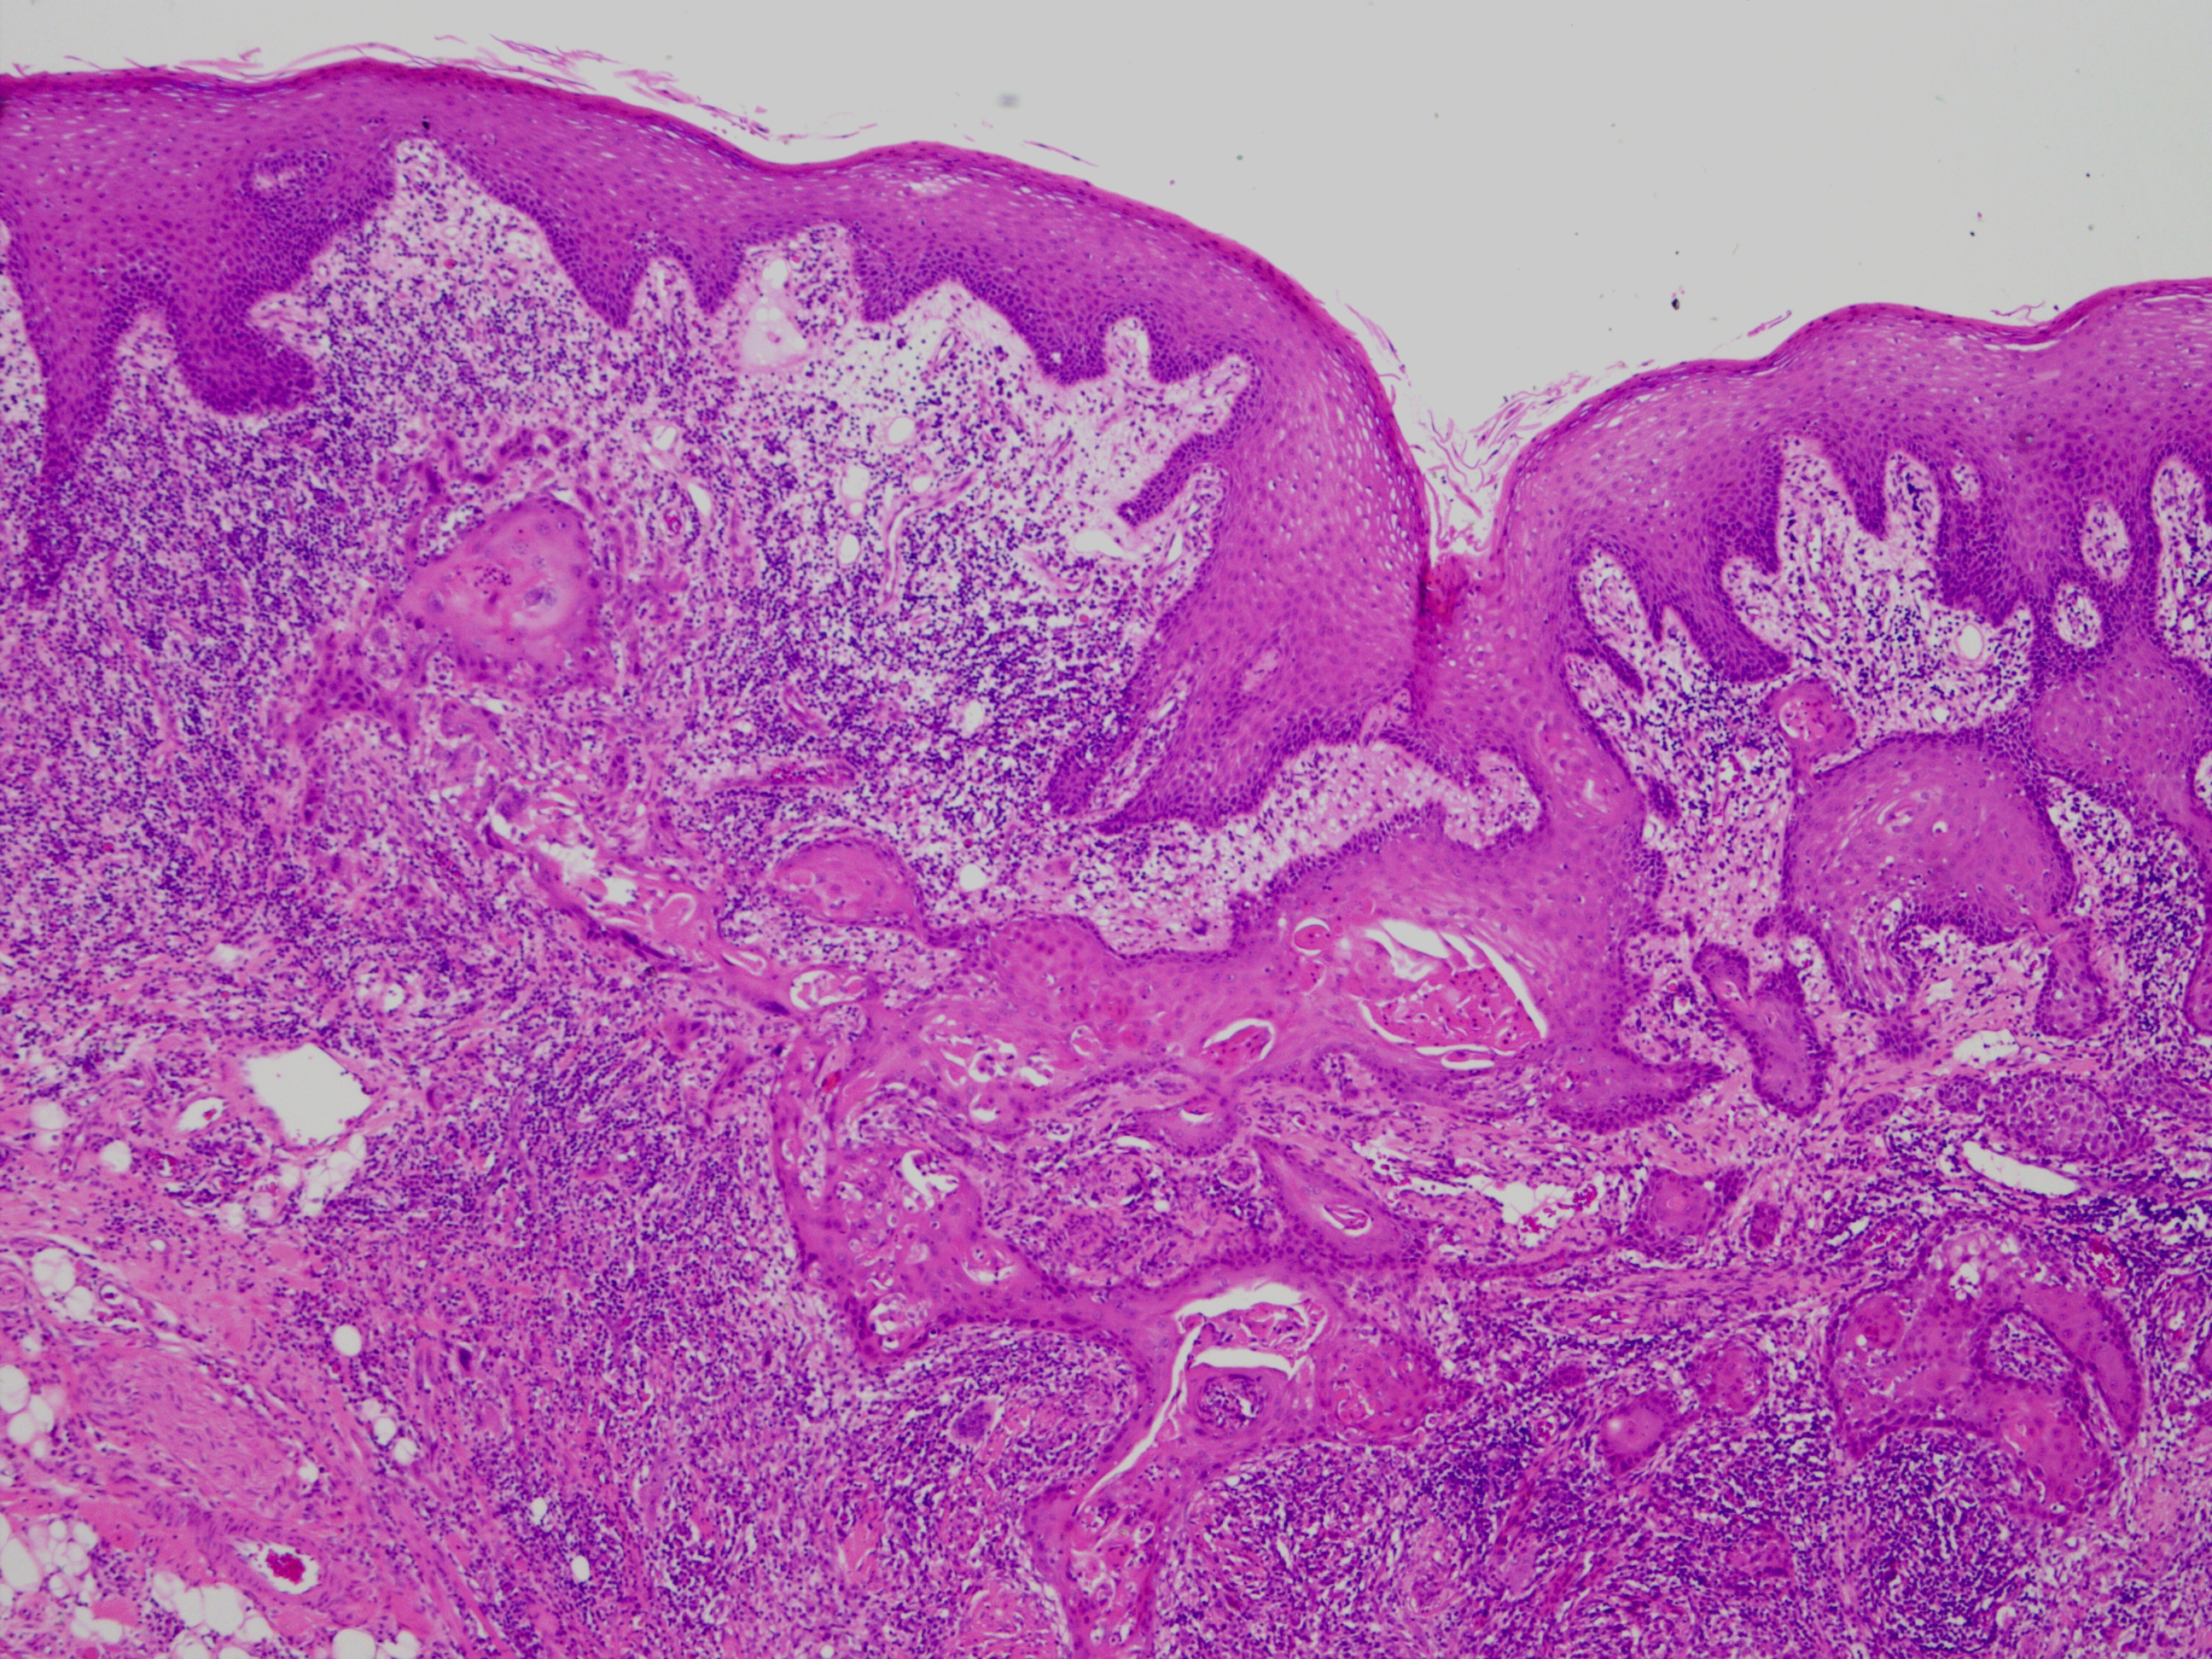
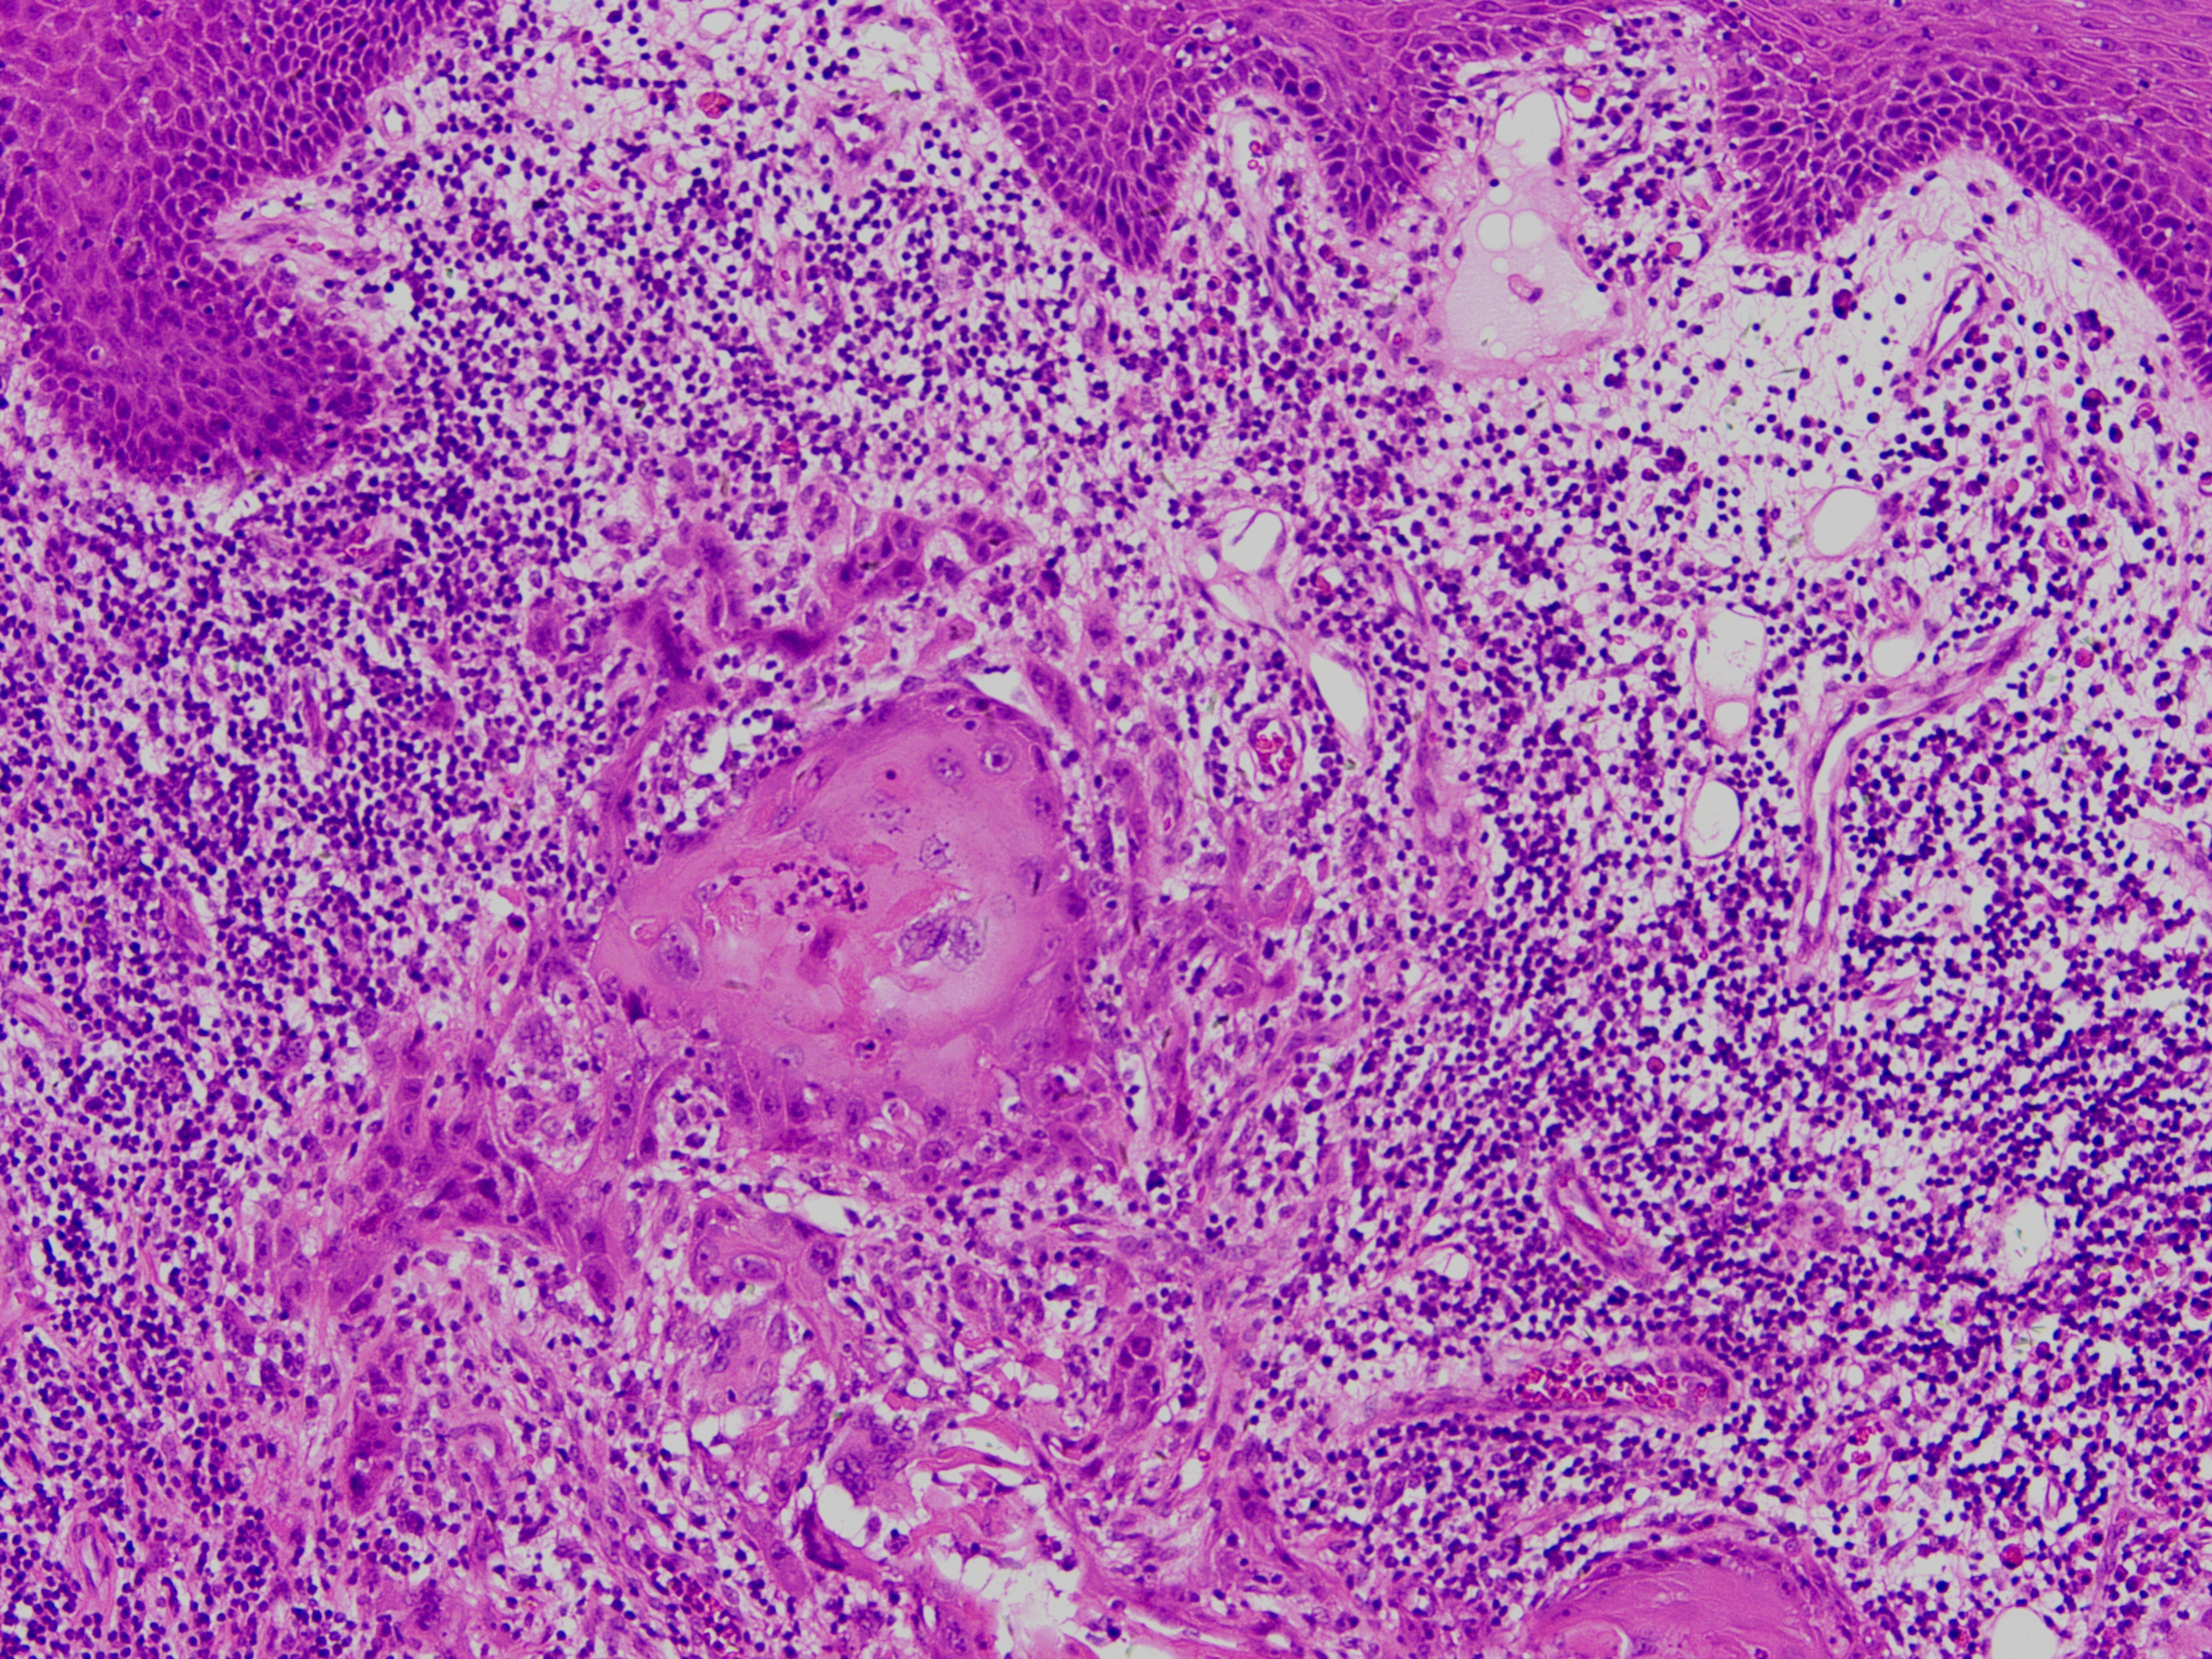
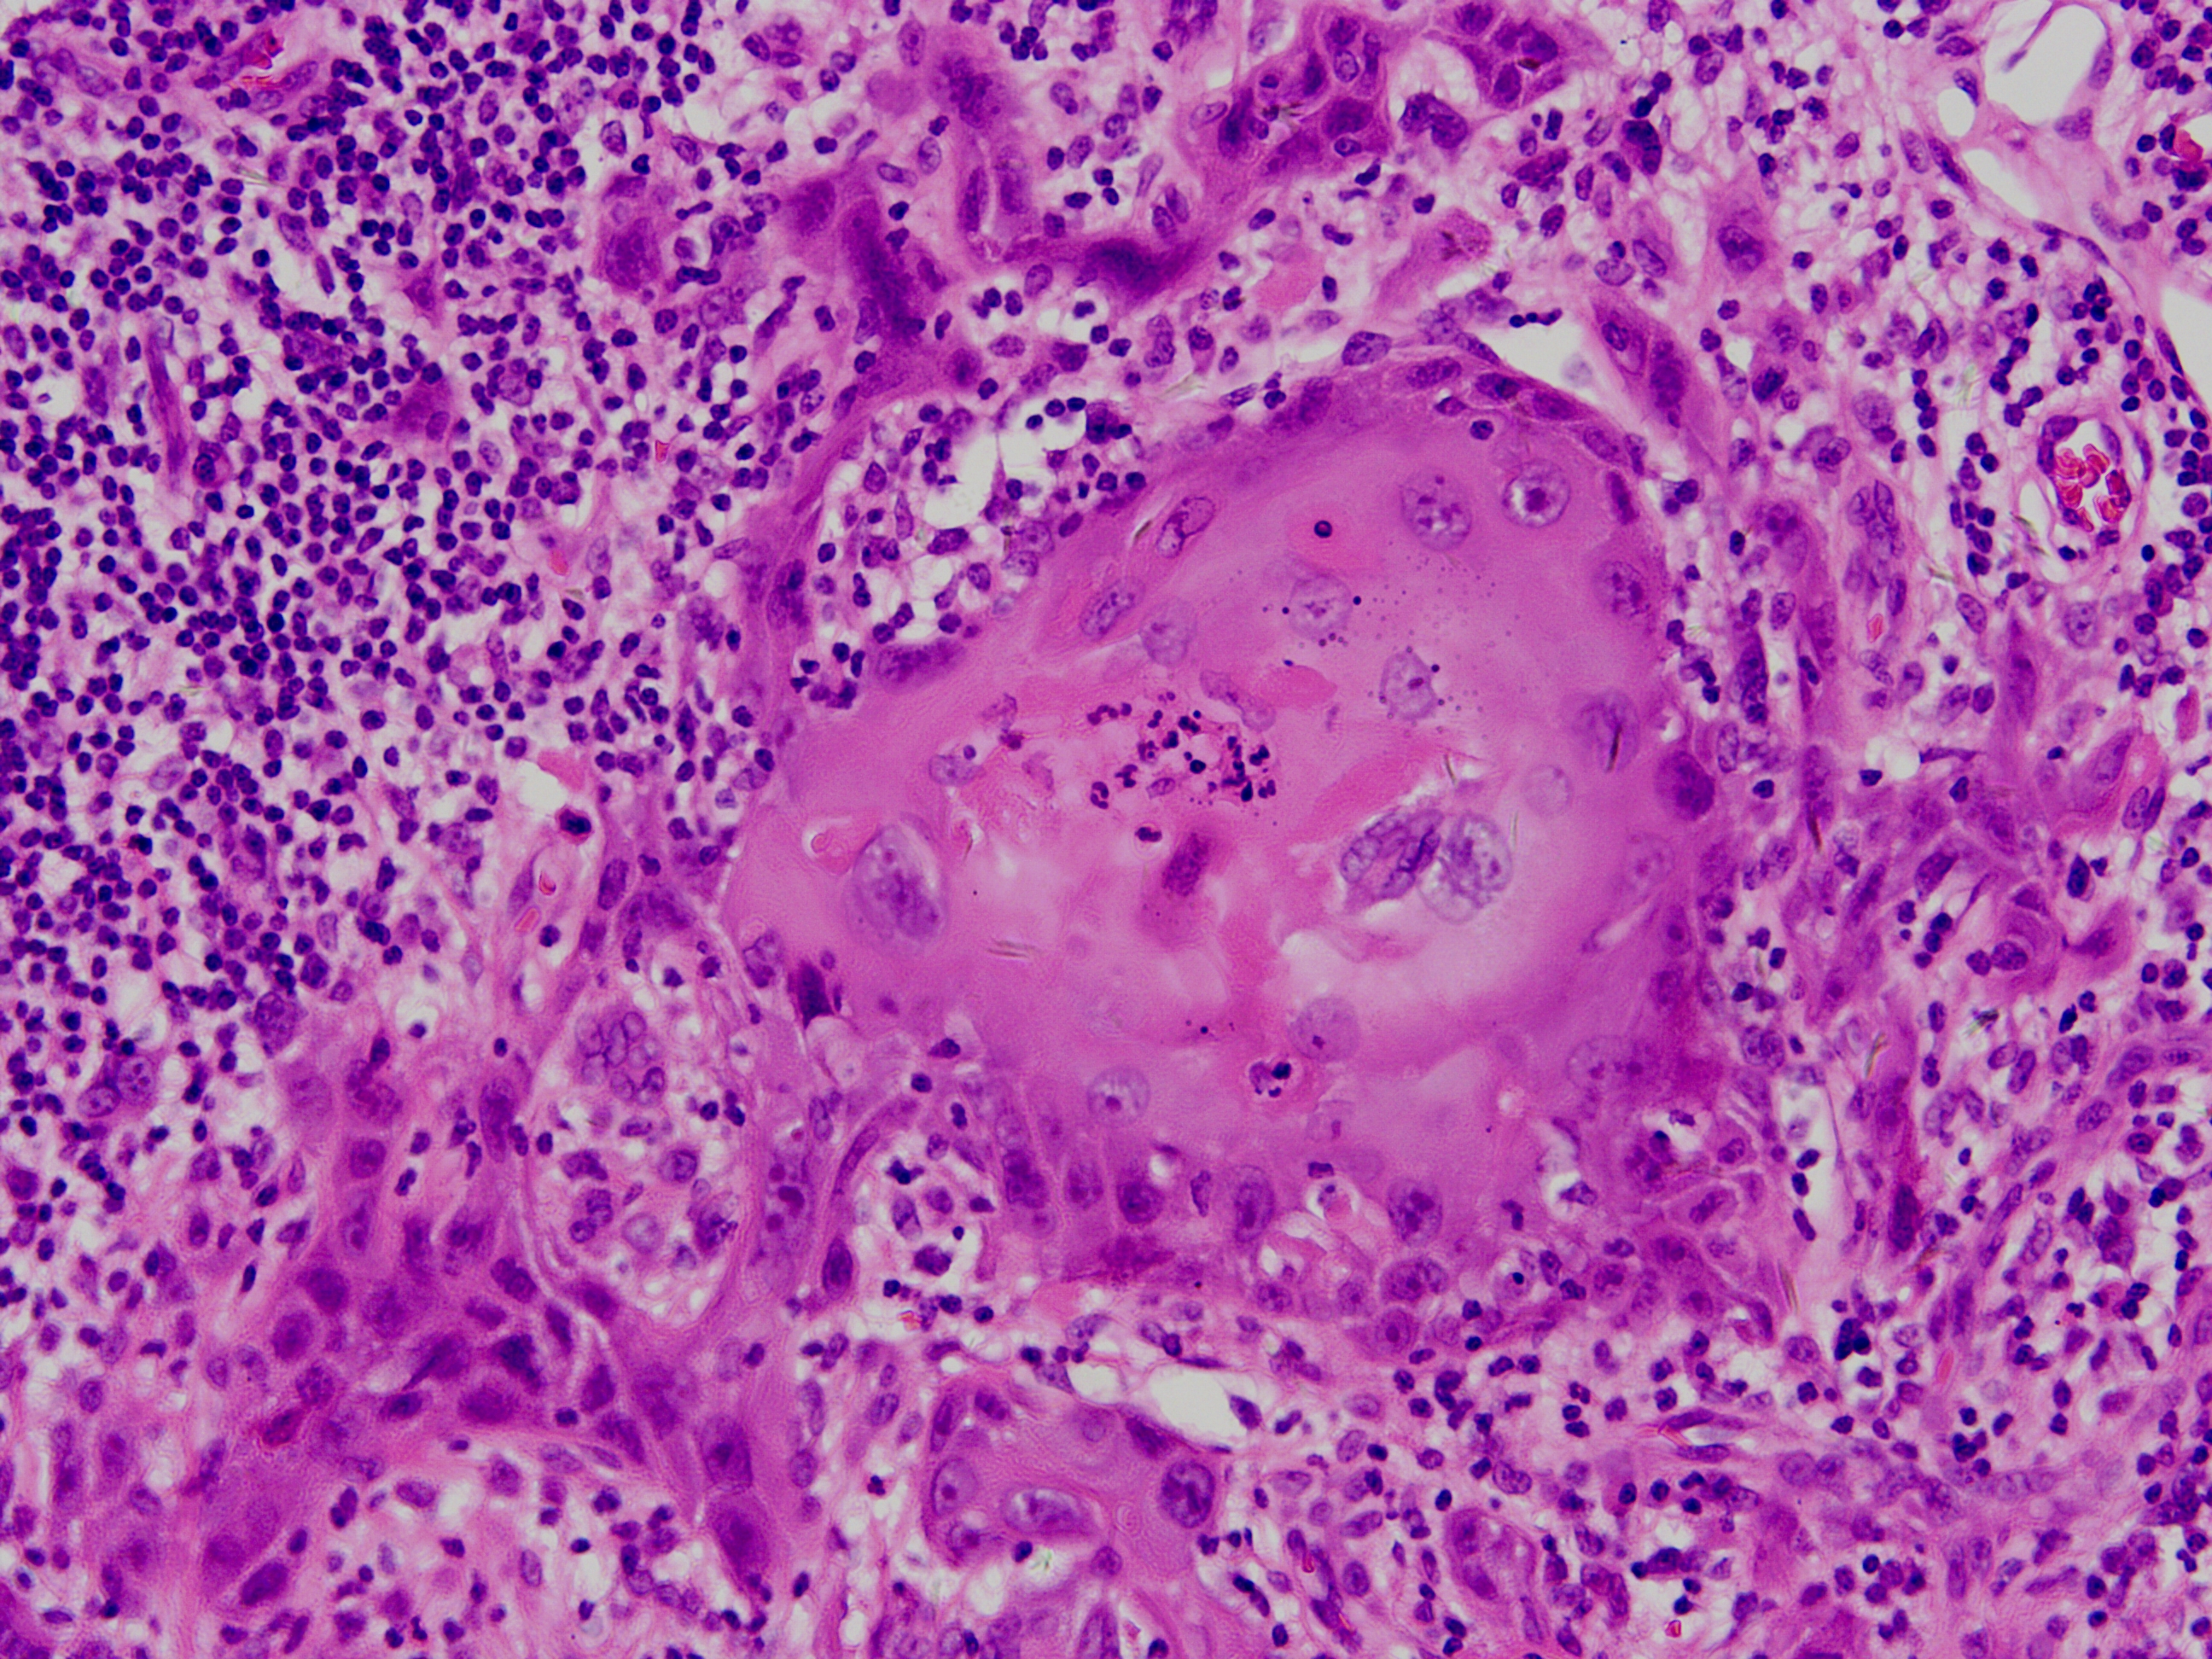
Three views of one area at ×40, ×100 and ×200, in that order: a lesion removed from the tongue, stained with H&E, showing the lesion.
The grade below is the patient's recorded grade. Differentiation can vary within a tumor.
The recorded diagnosis is moderately differentiated oral squamous cell carcinoma.